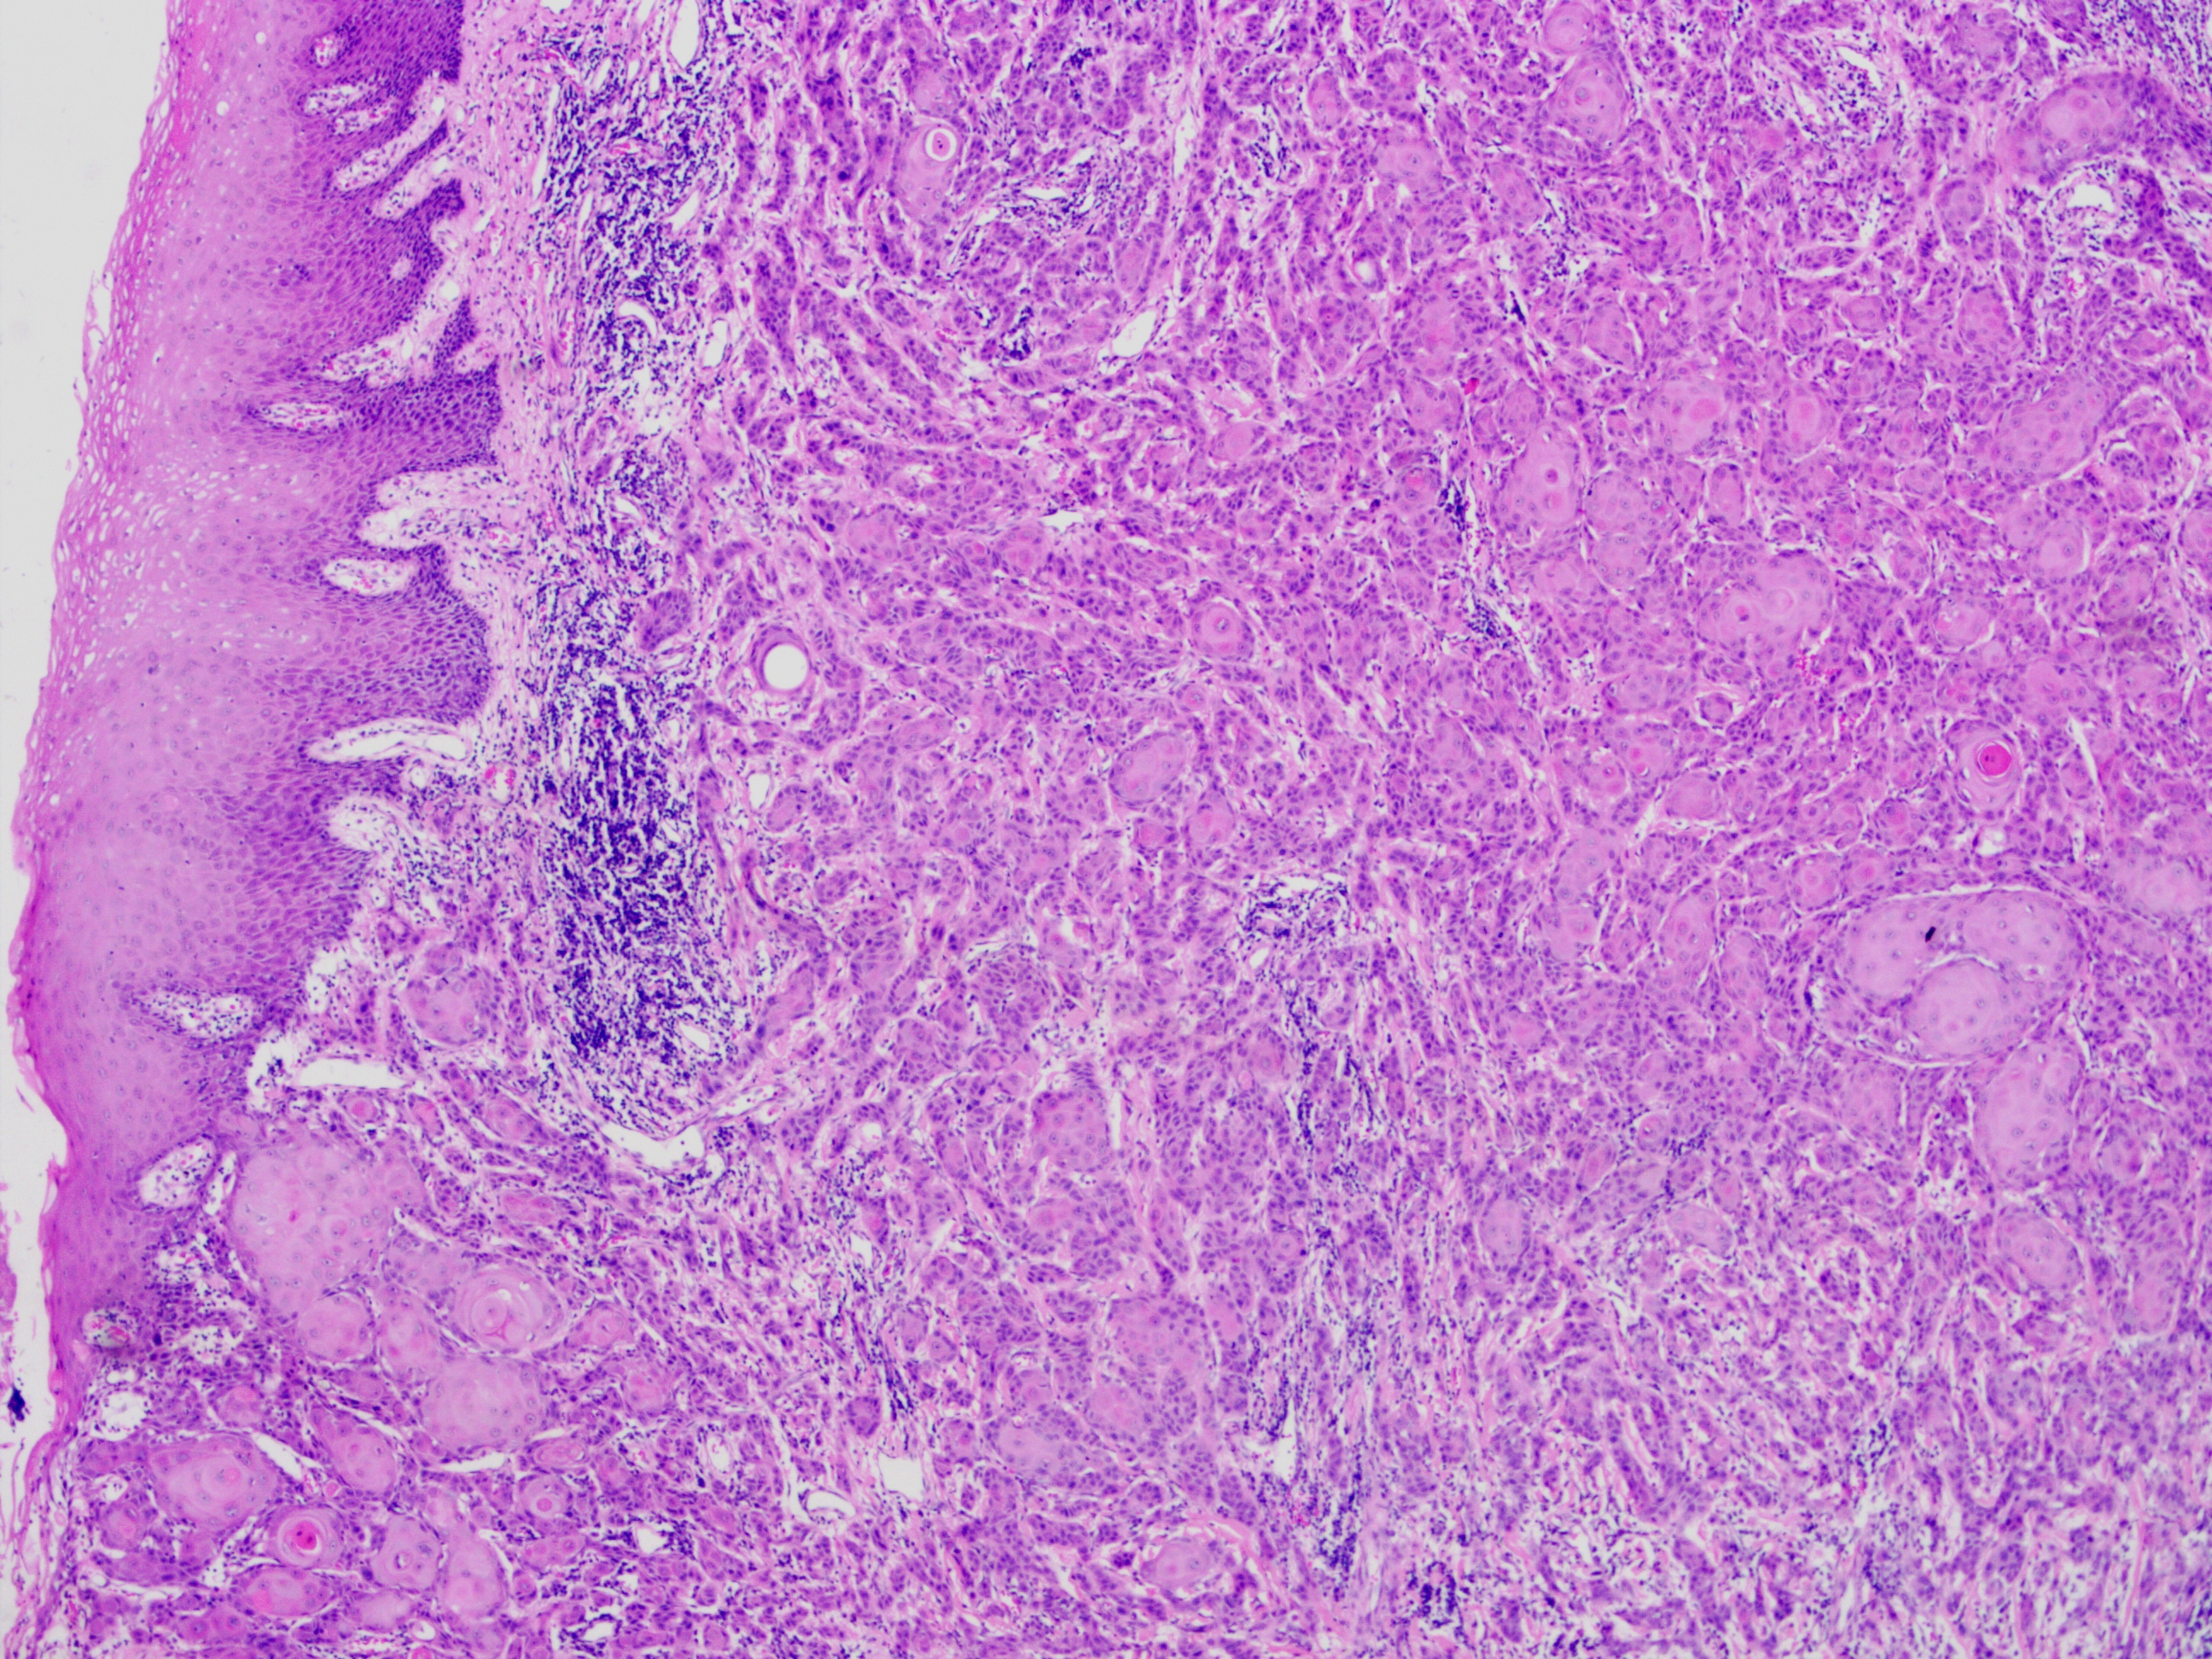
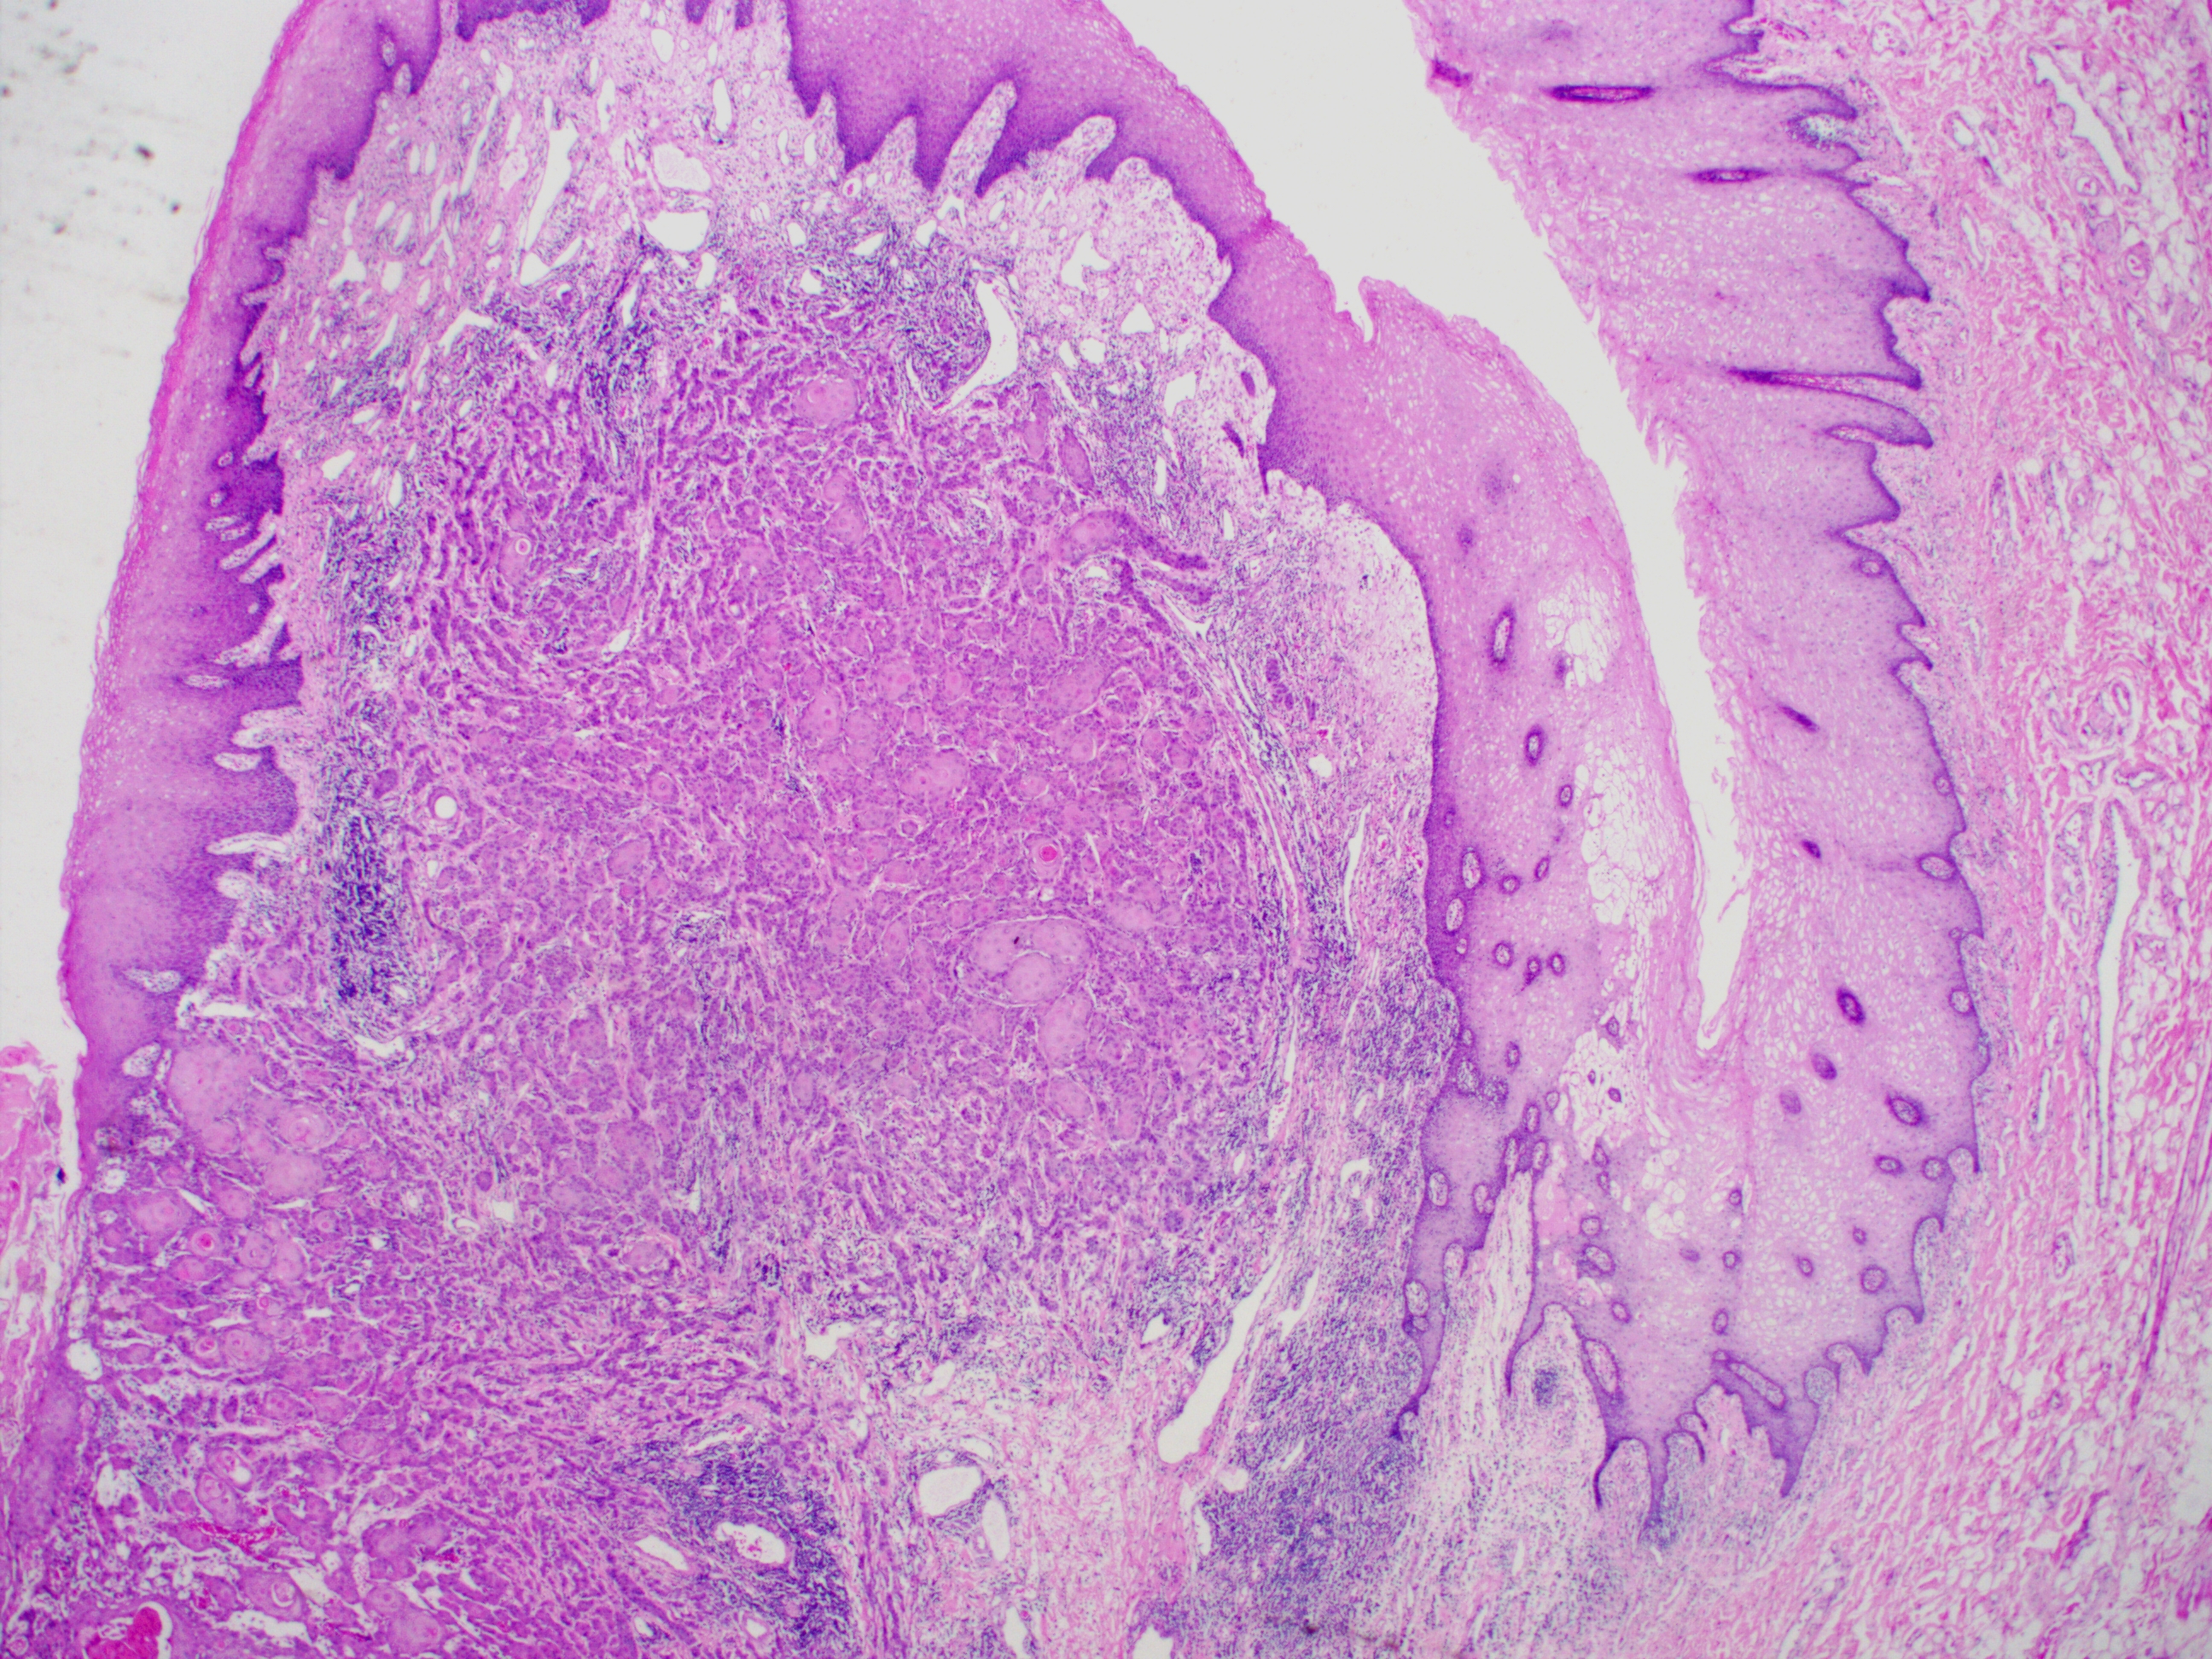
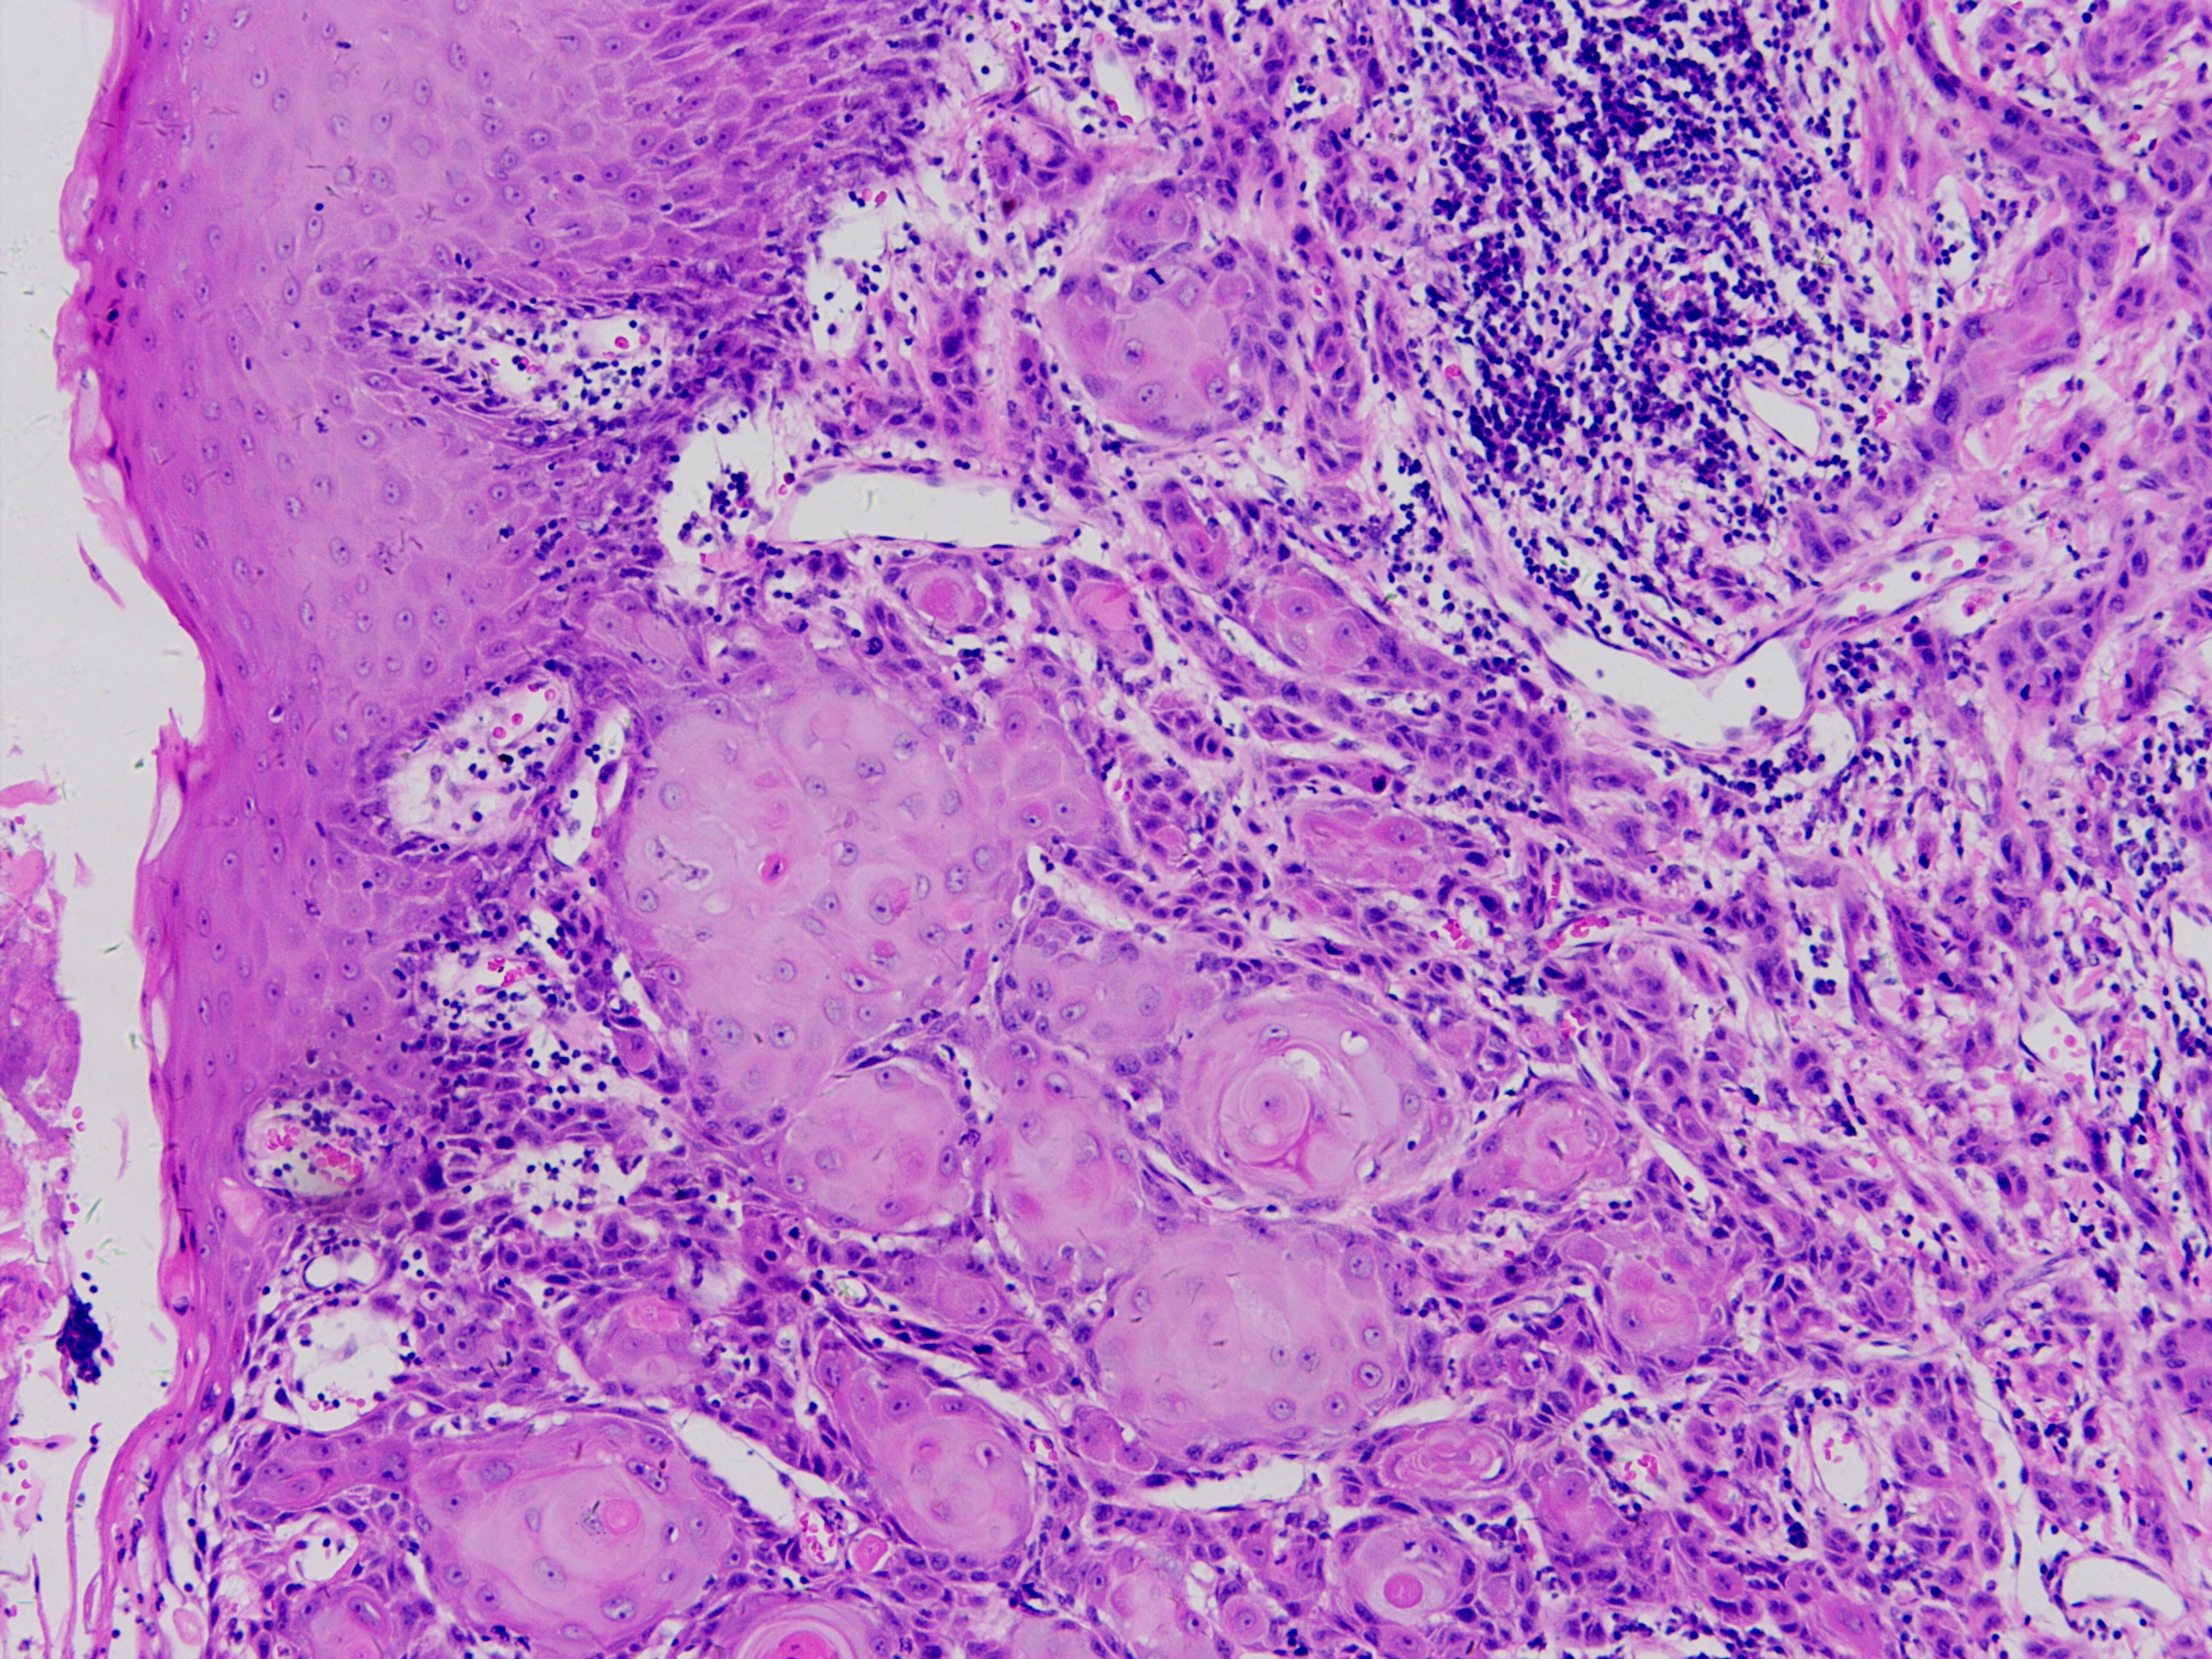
H&E-stained tissue from a patient who had surgery for a lesion of the buccal mucosa. The photos show the tumor with objectives of 4×, 2× and 10×, in that order.
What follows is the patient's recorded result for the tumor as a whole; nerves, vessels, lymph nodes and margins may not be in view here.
The recorded diagnosis is oral squamous cell carcinoma, well differentiated. The patient's record lists regional lymph node metastasis. The record does not list perineural invasion or vascular invasion. The surgical margin was negative.